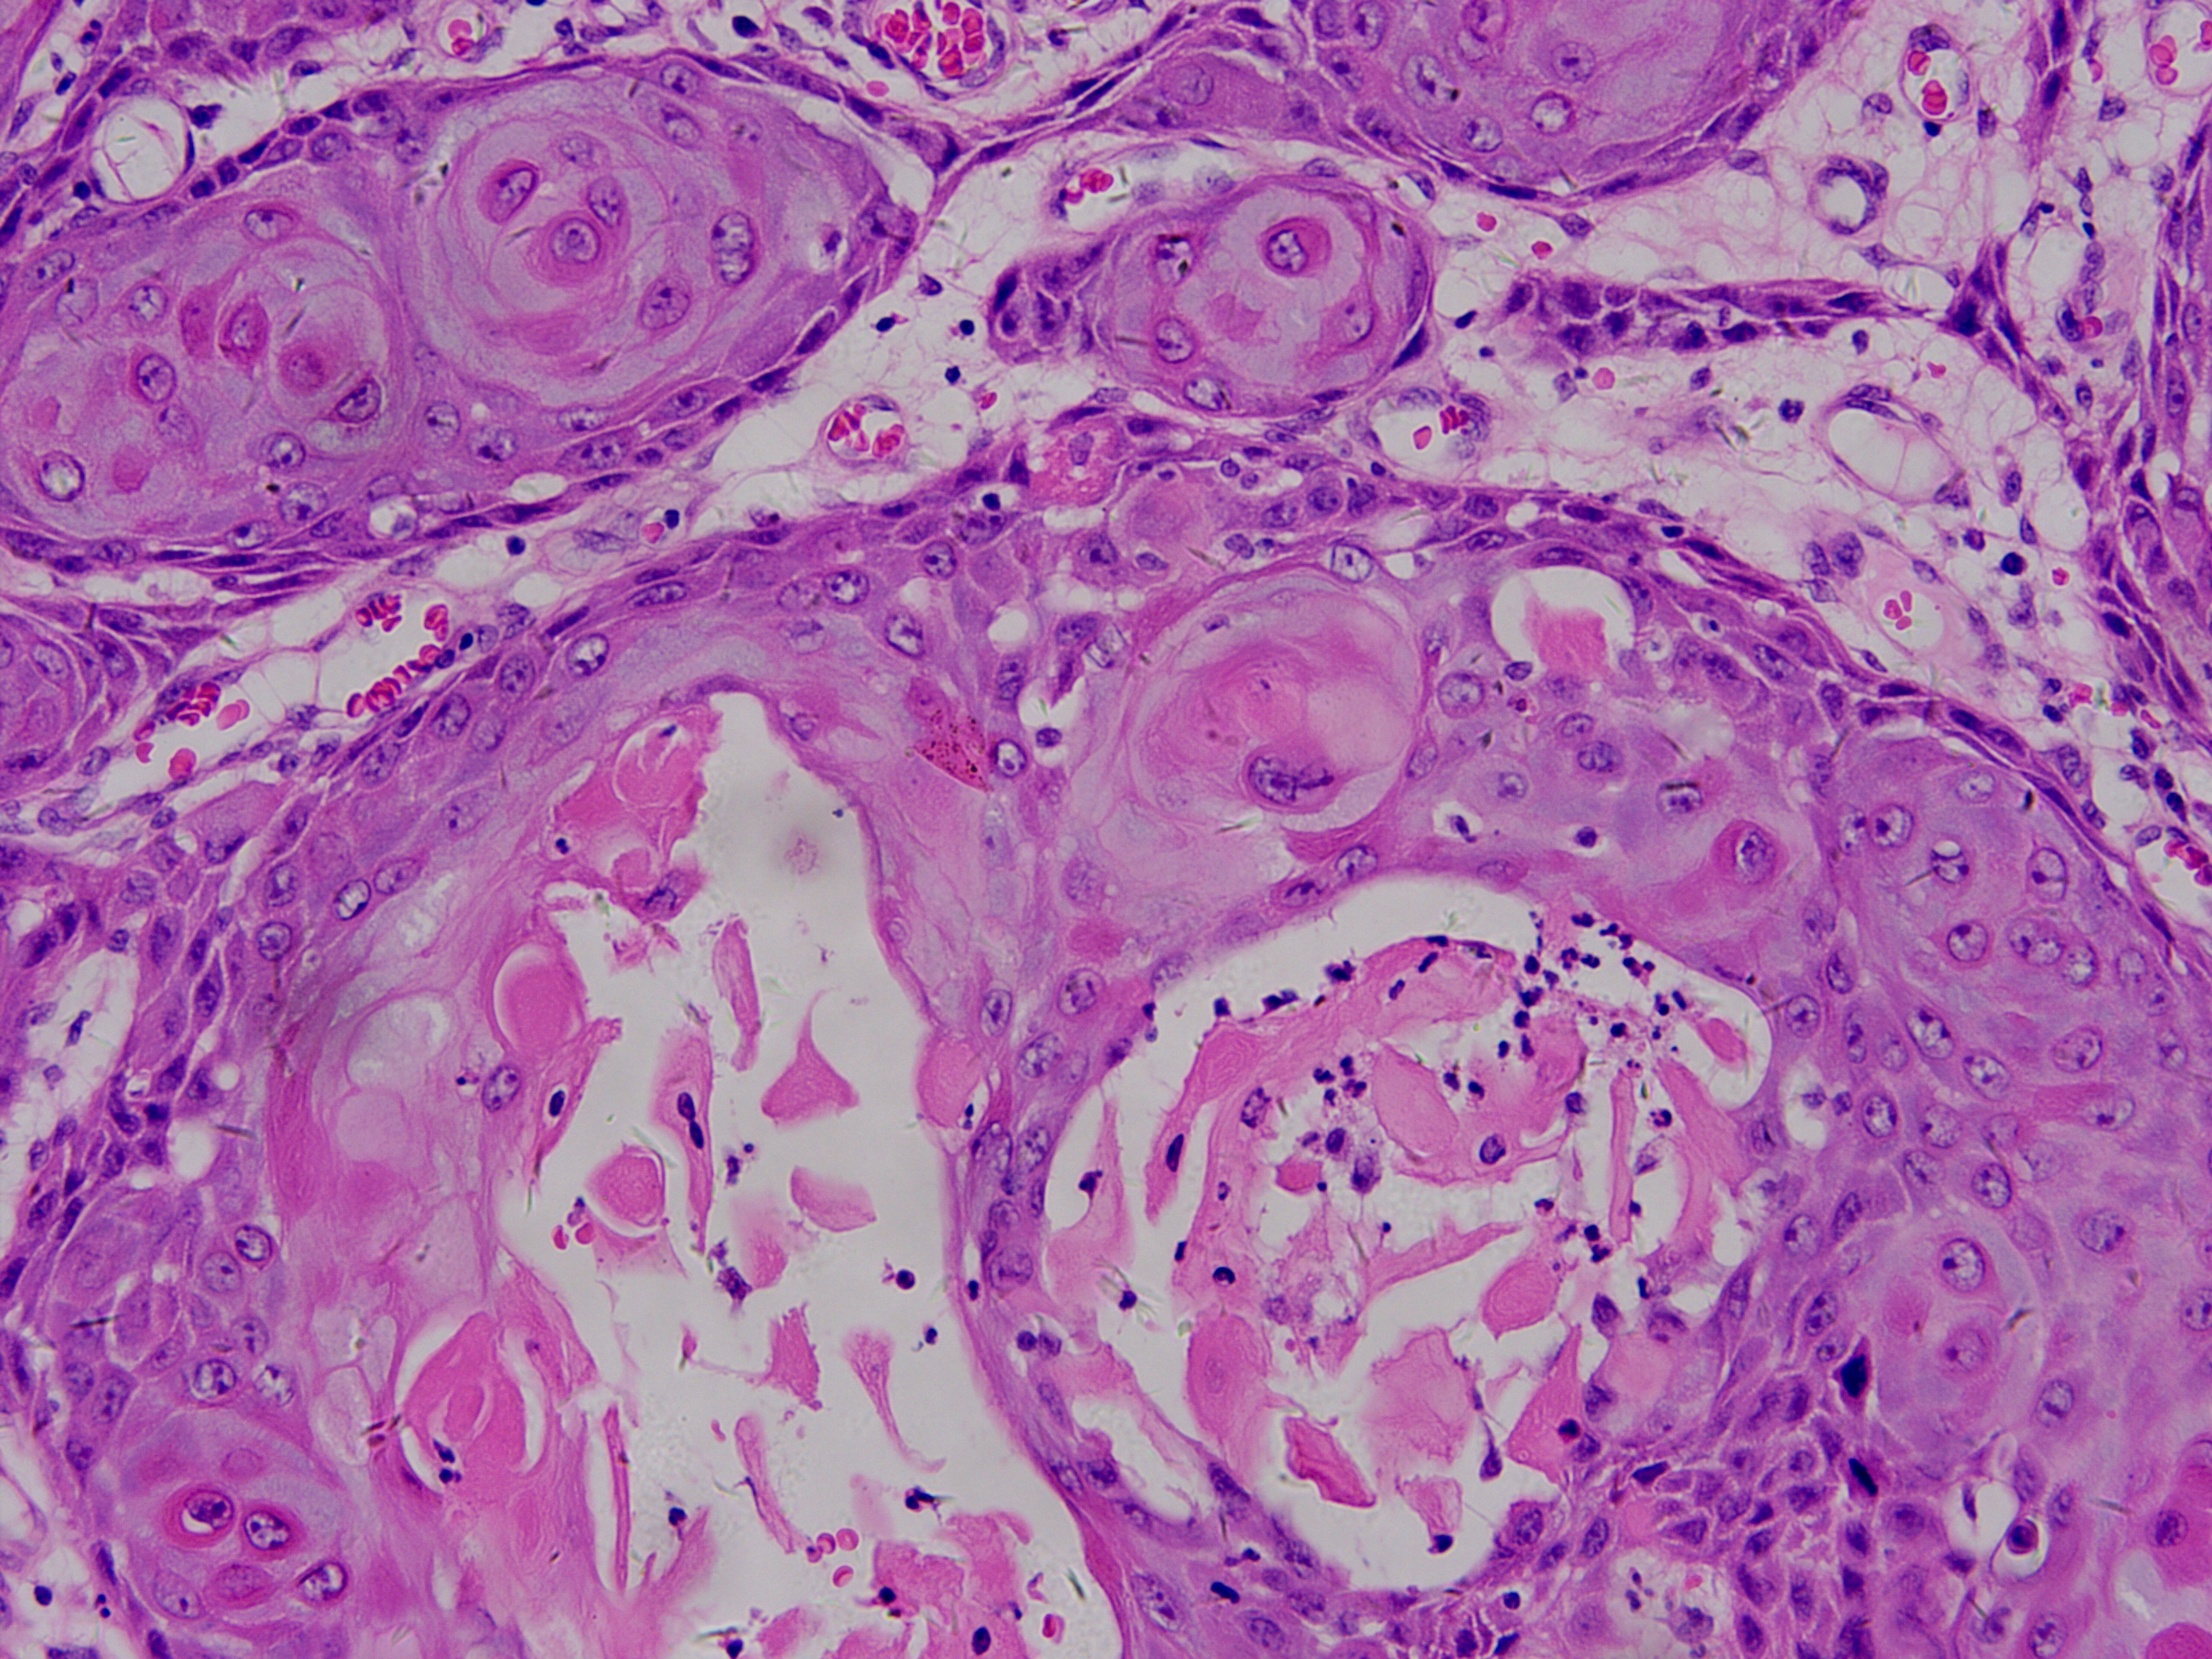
Figure 1. H&E, 20x objective.
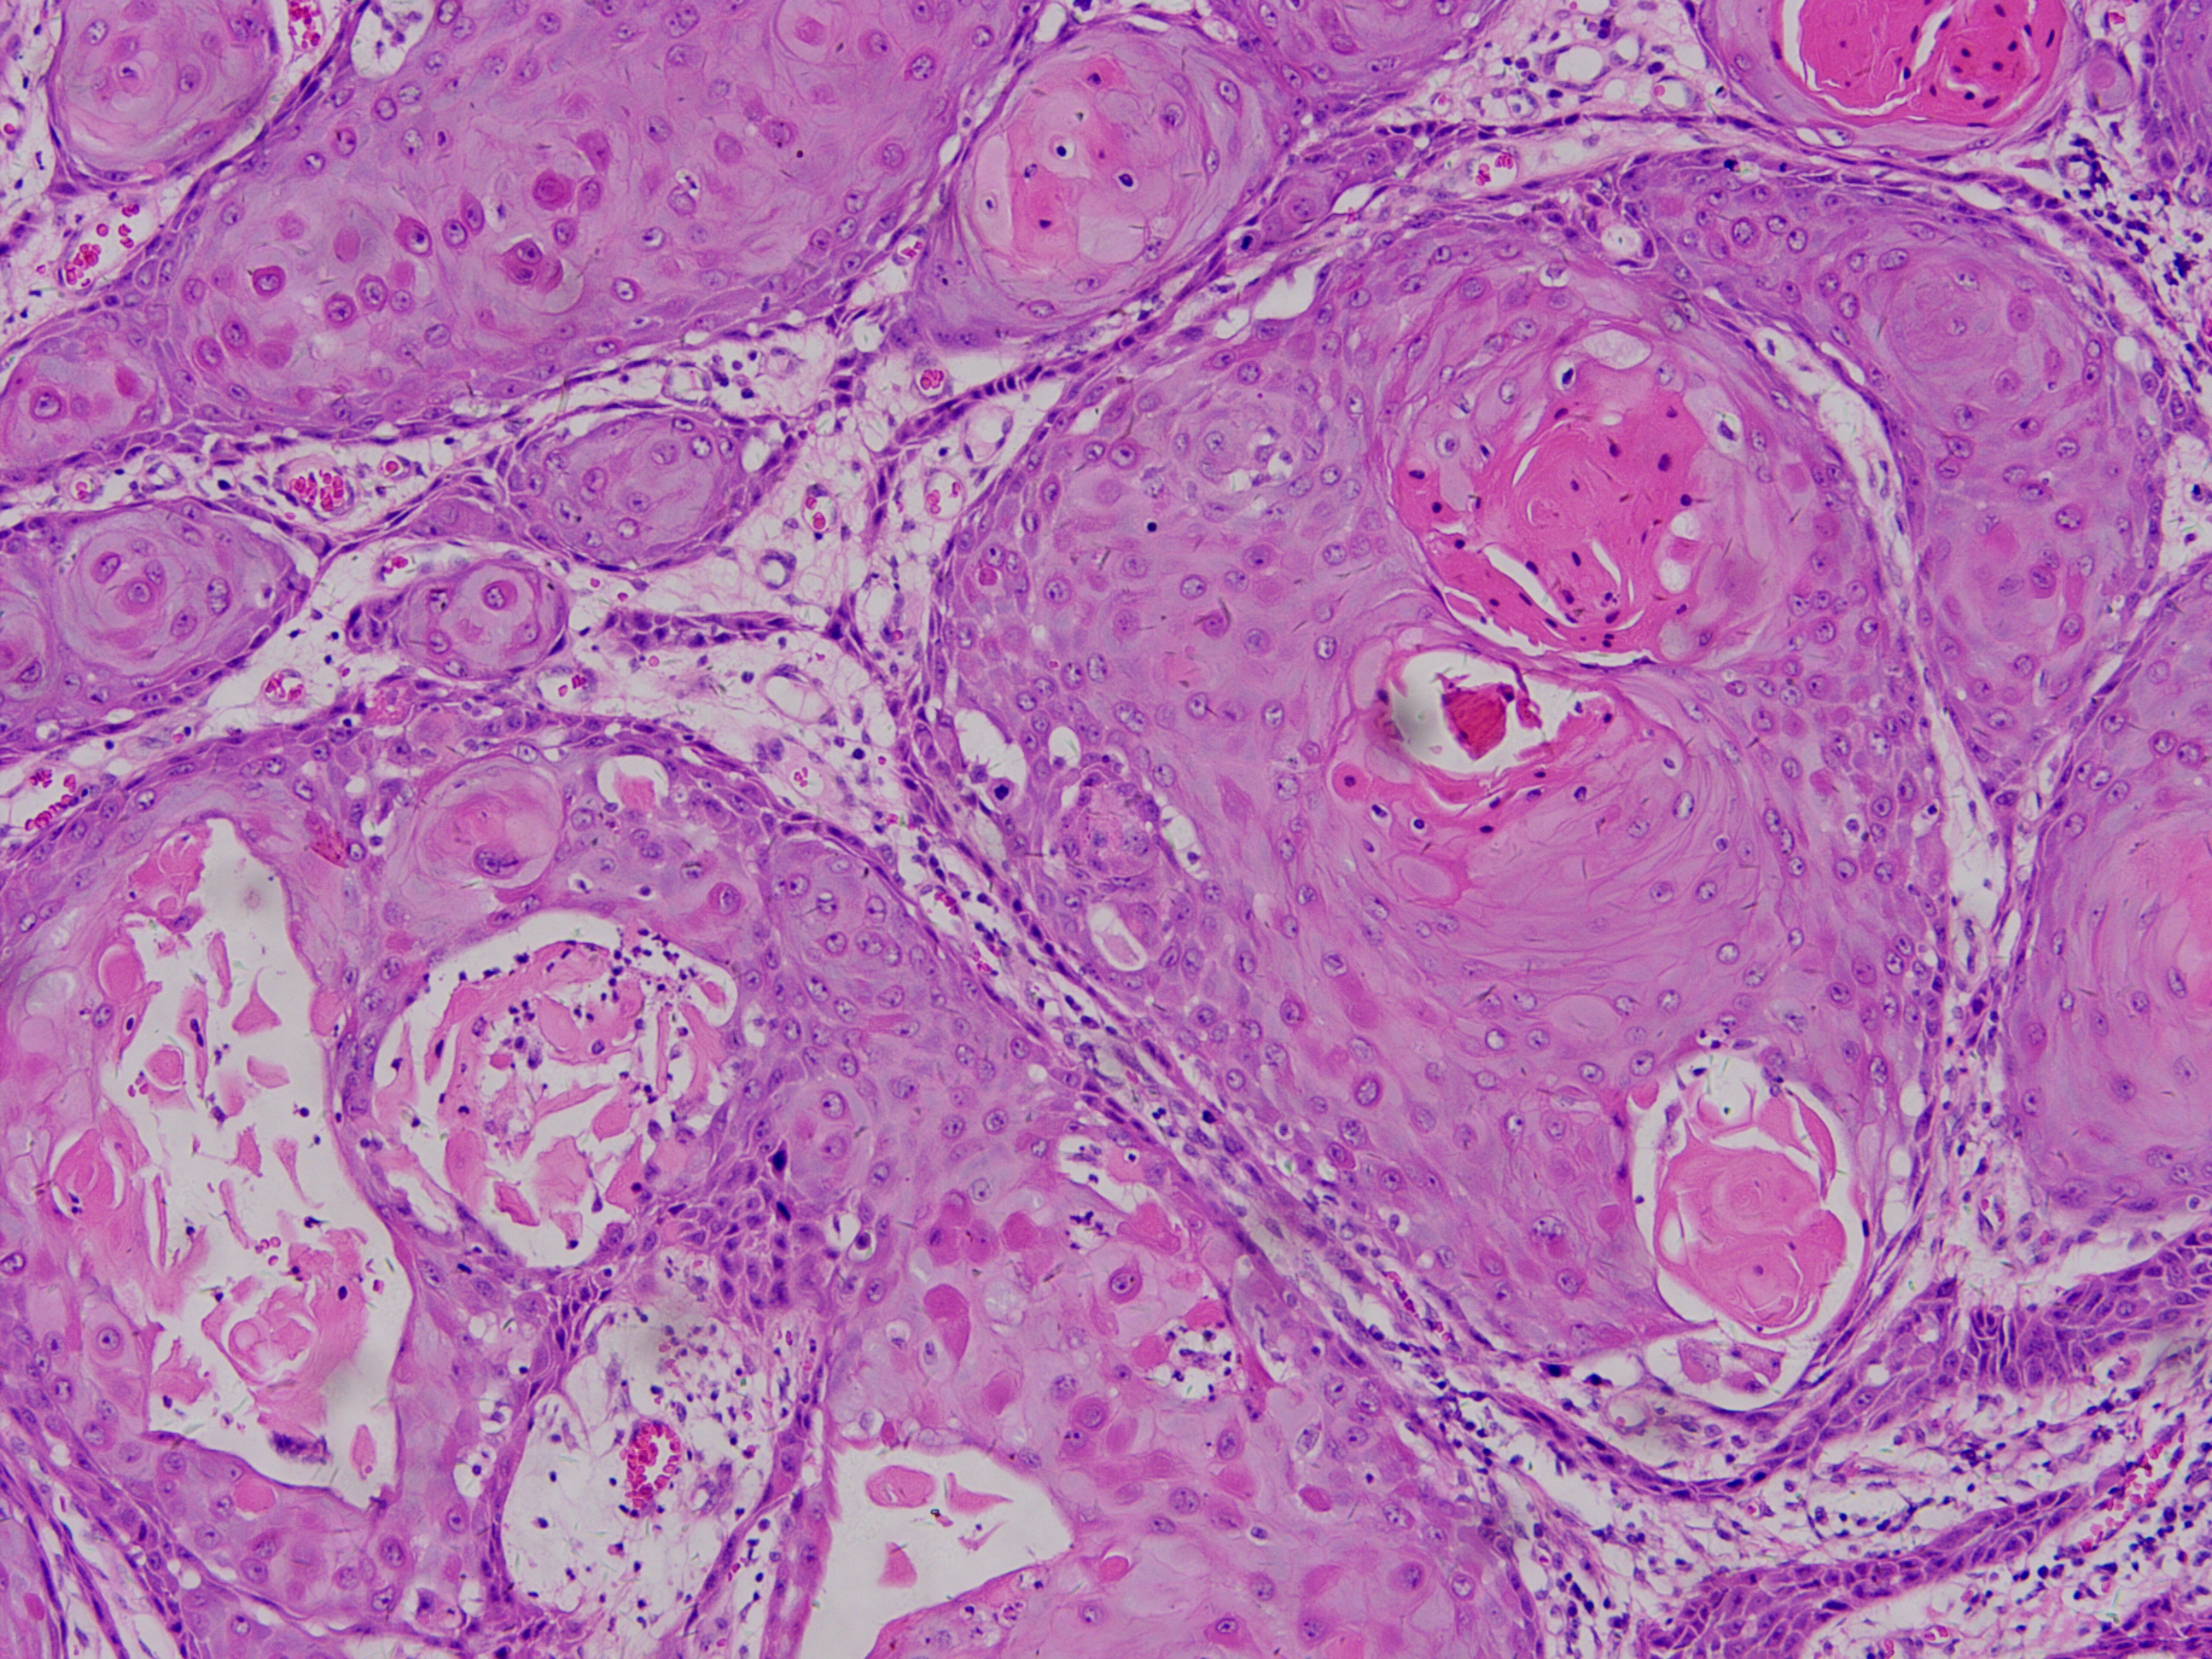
Figure 2. H&E, 10x objective.
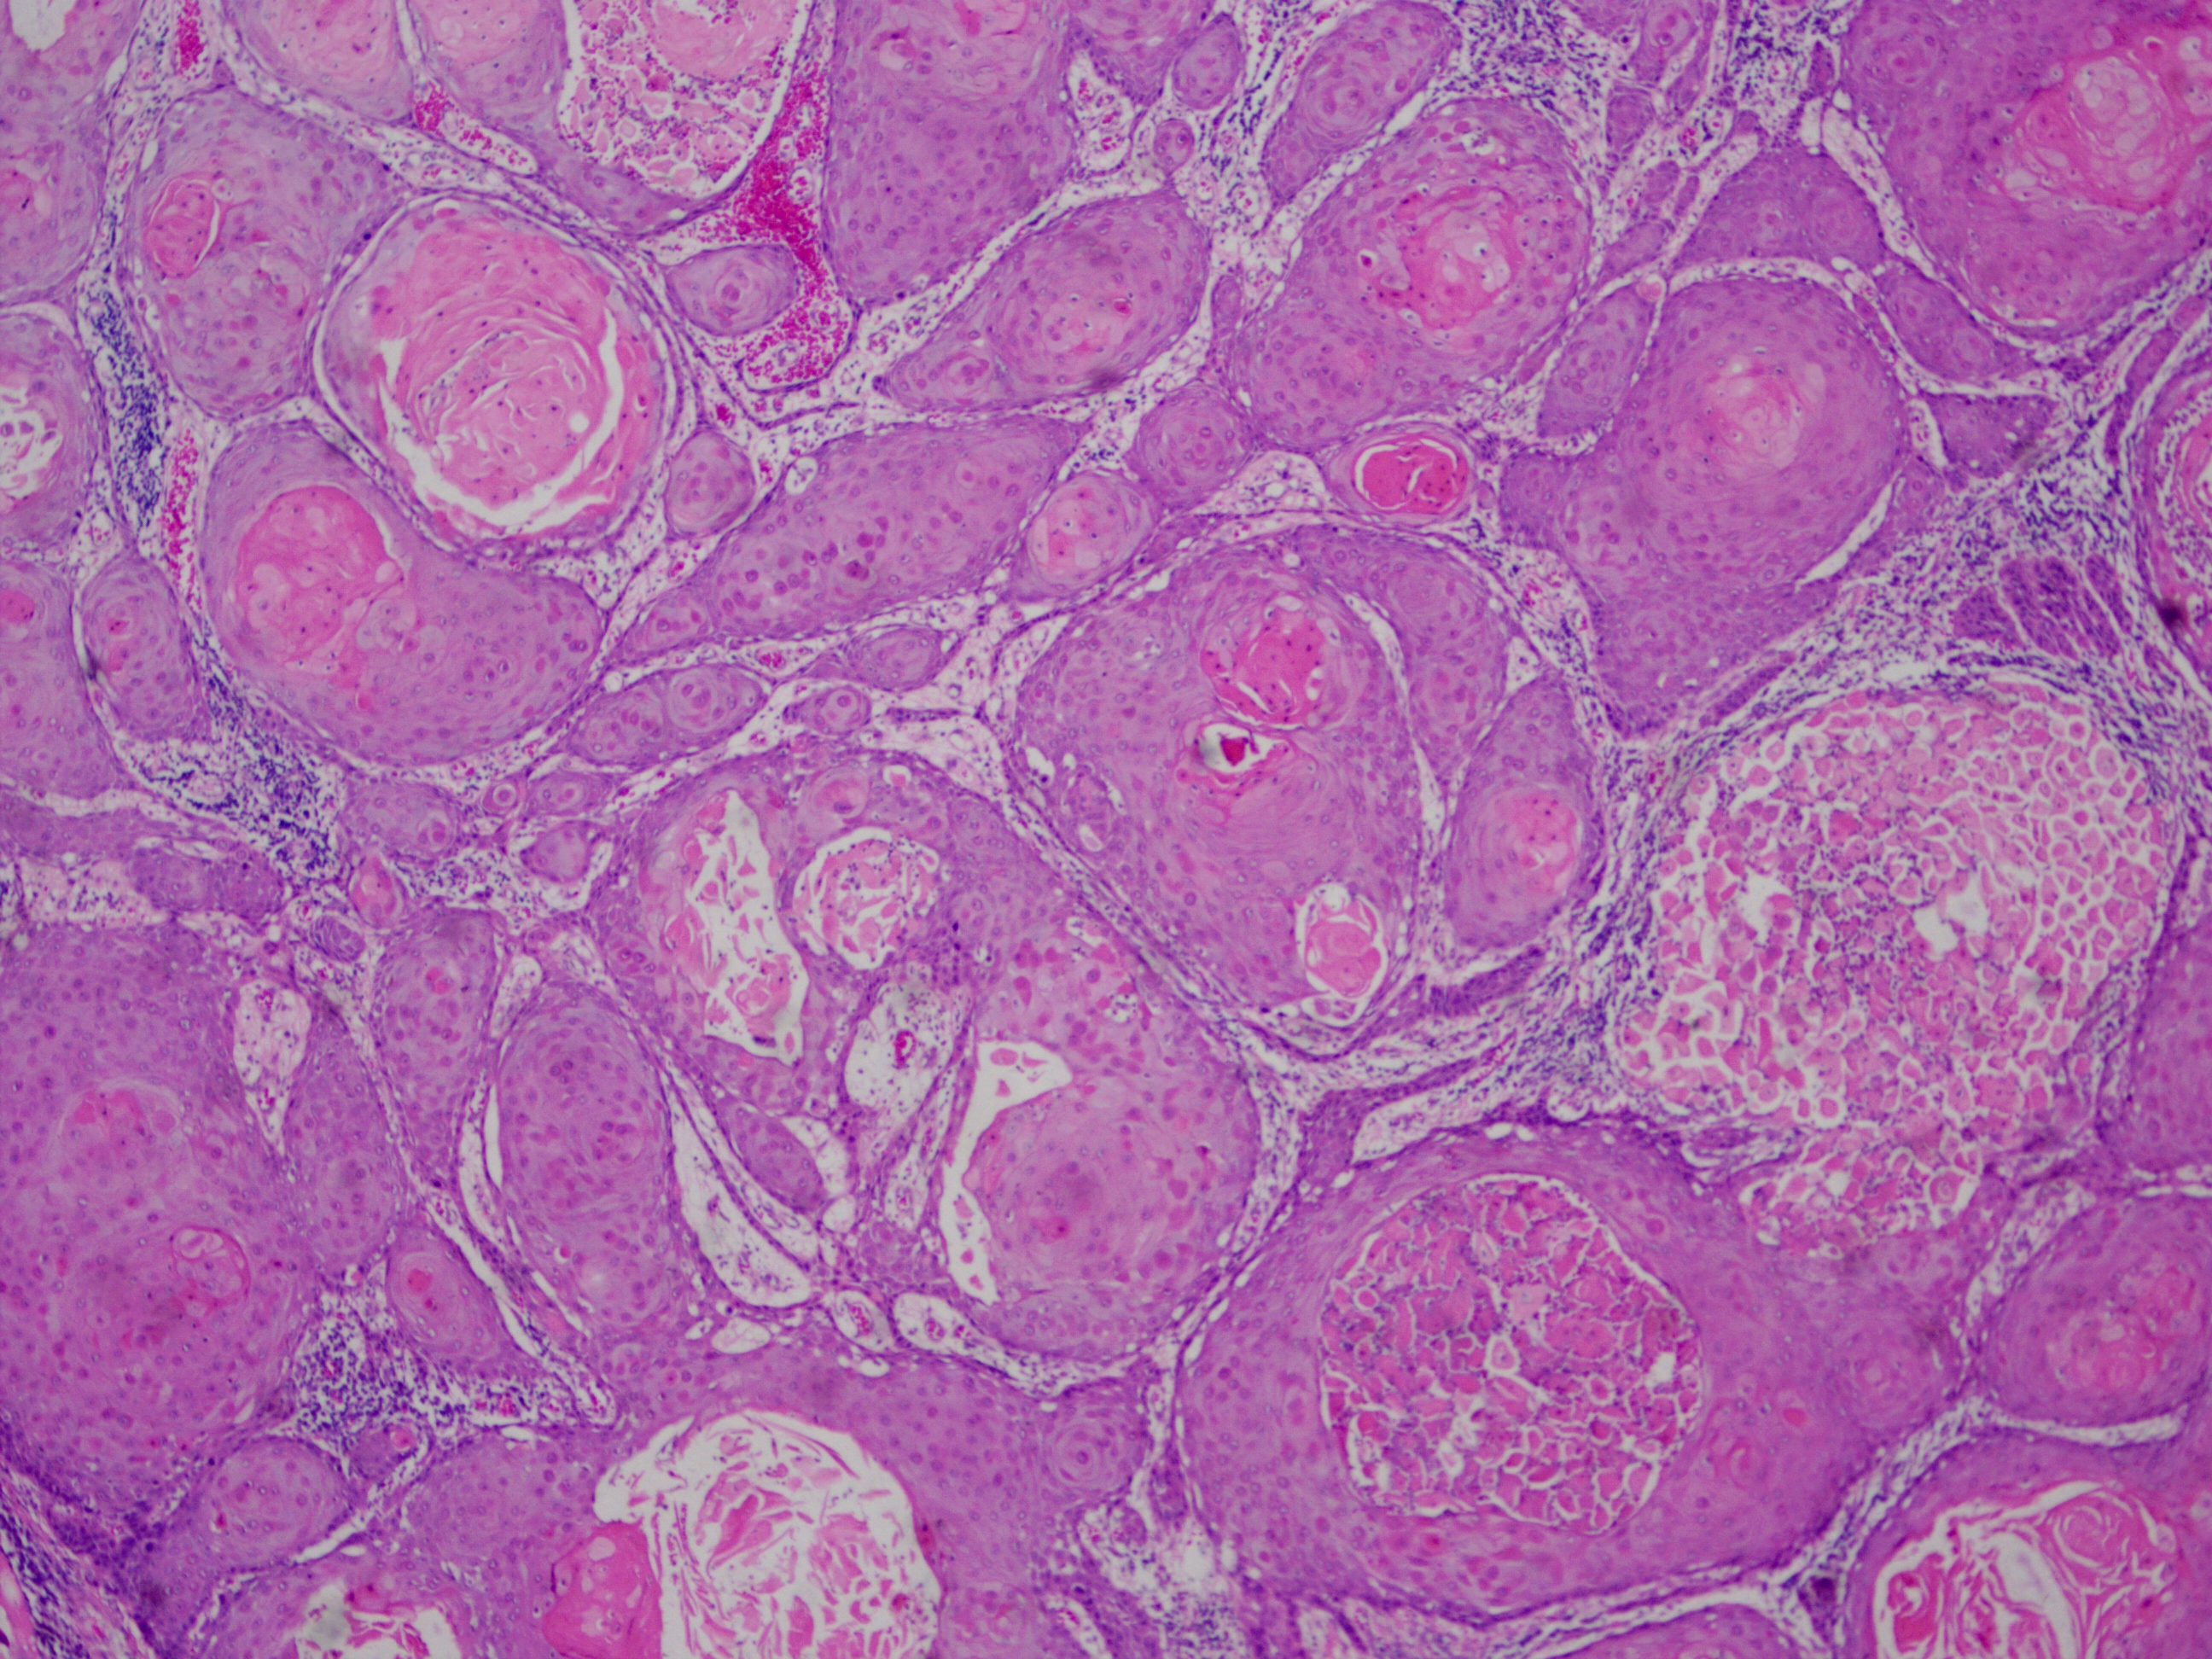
Figure 3. H&E, 4x objective.
Light microscopy, hematoxylin and eosin stain, tissue from the gingiva or jaw. In view is the center of the lesion.
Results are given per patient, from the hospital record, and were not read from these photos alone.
The diagnosis is well differentiated squamous cell carcinoma of the gingiva or jaw. The record shows no vascular invasion, perineural invasion or regional lymph node metastasis. The resection margin was negative.